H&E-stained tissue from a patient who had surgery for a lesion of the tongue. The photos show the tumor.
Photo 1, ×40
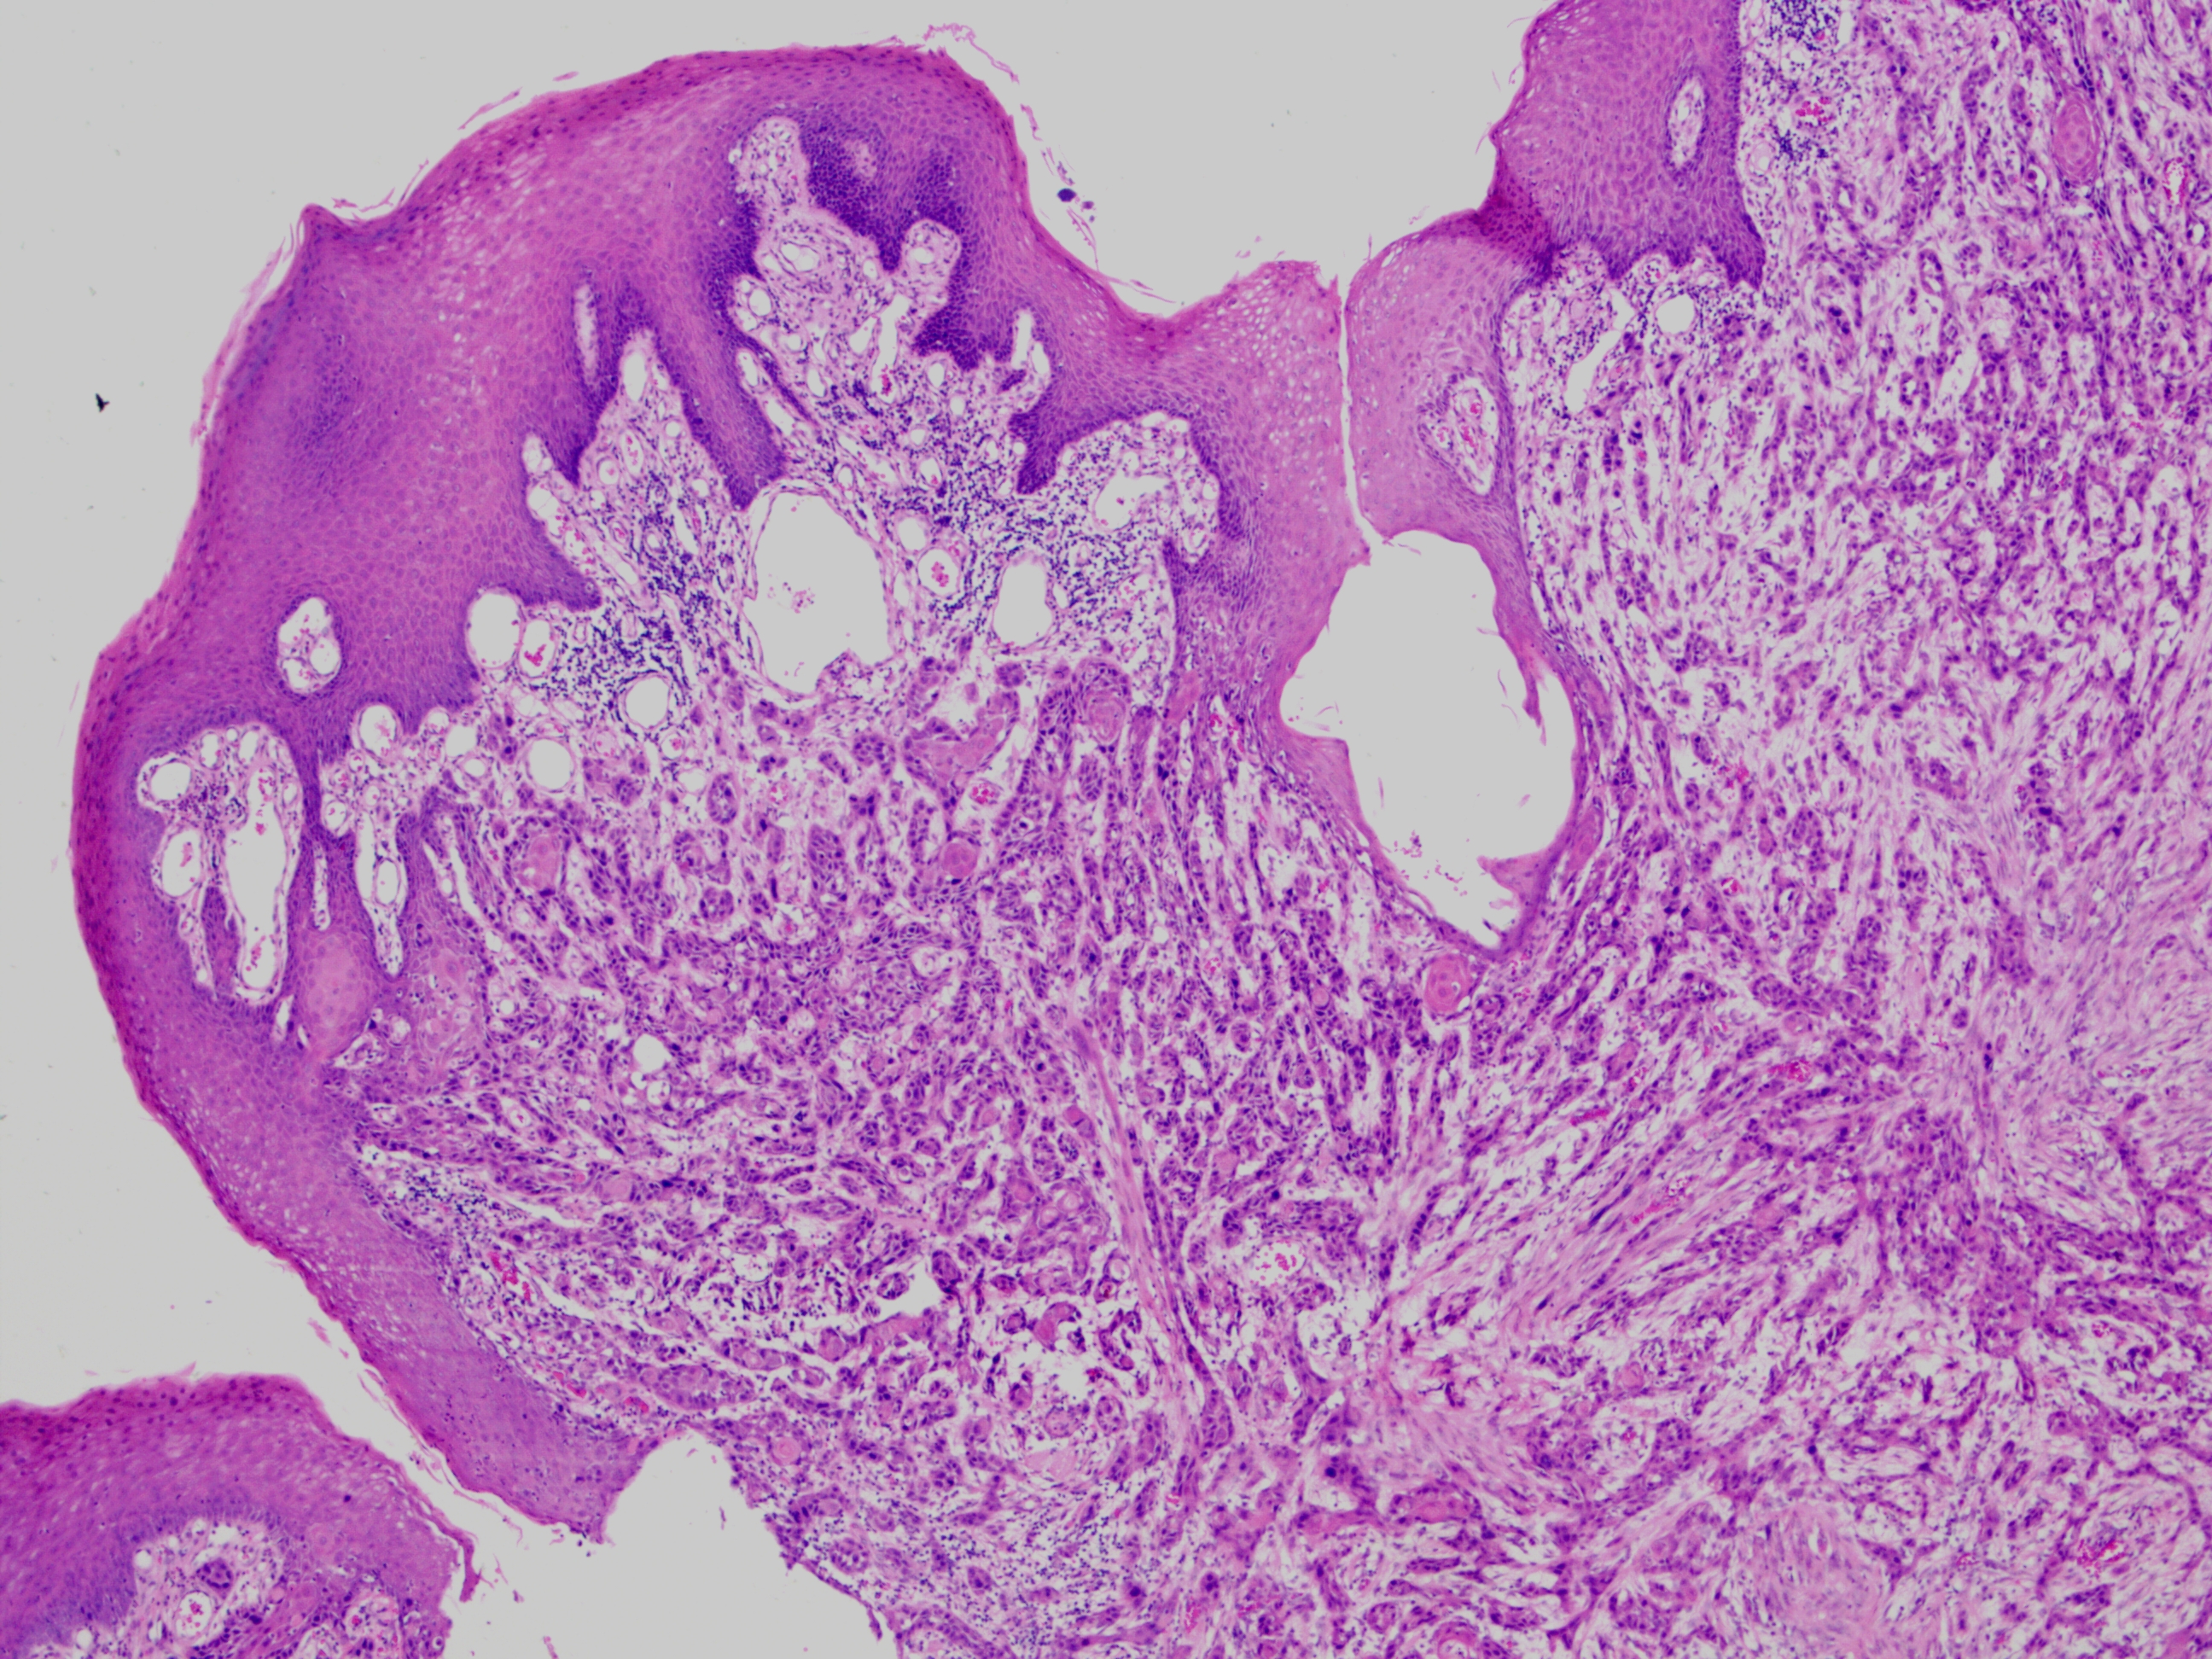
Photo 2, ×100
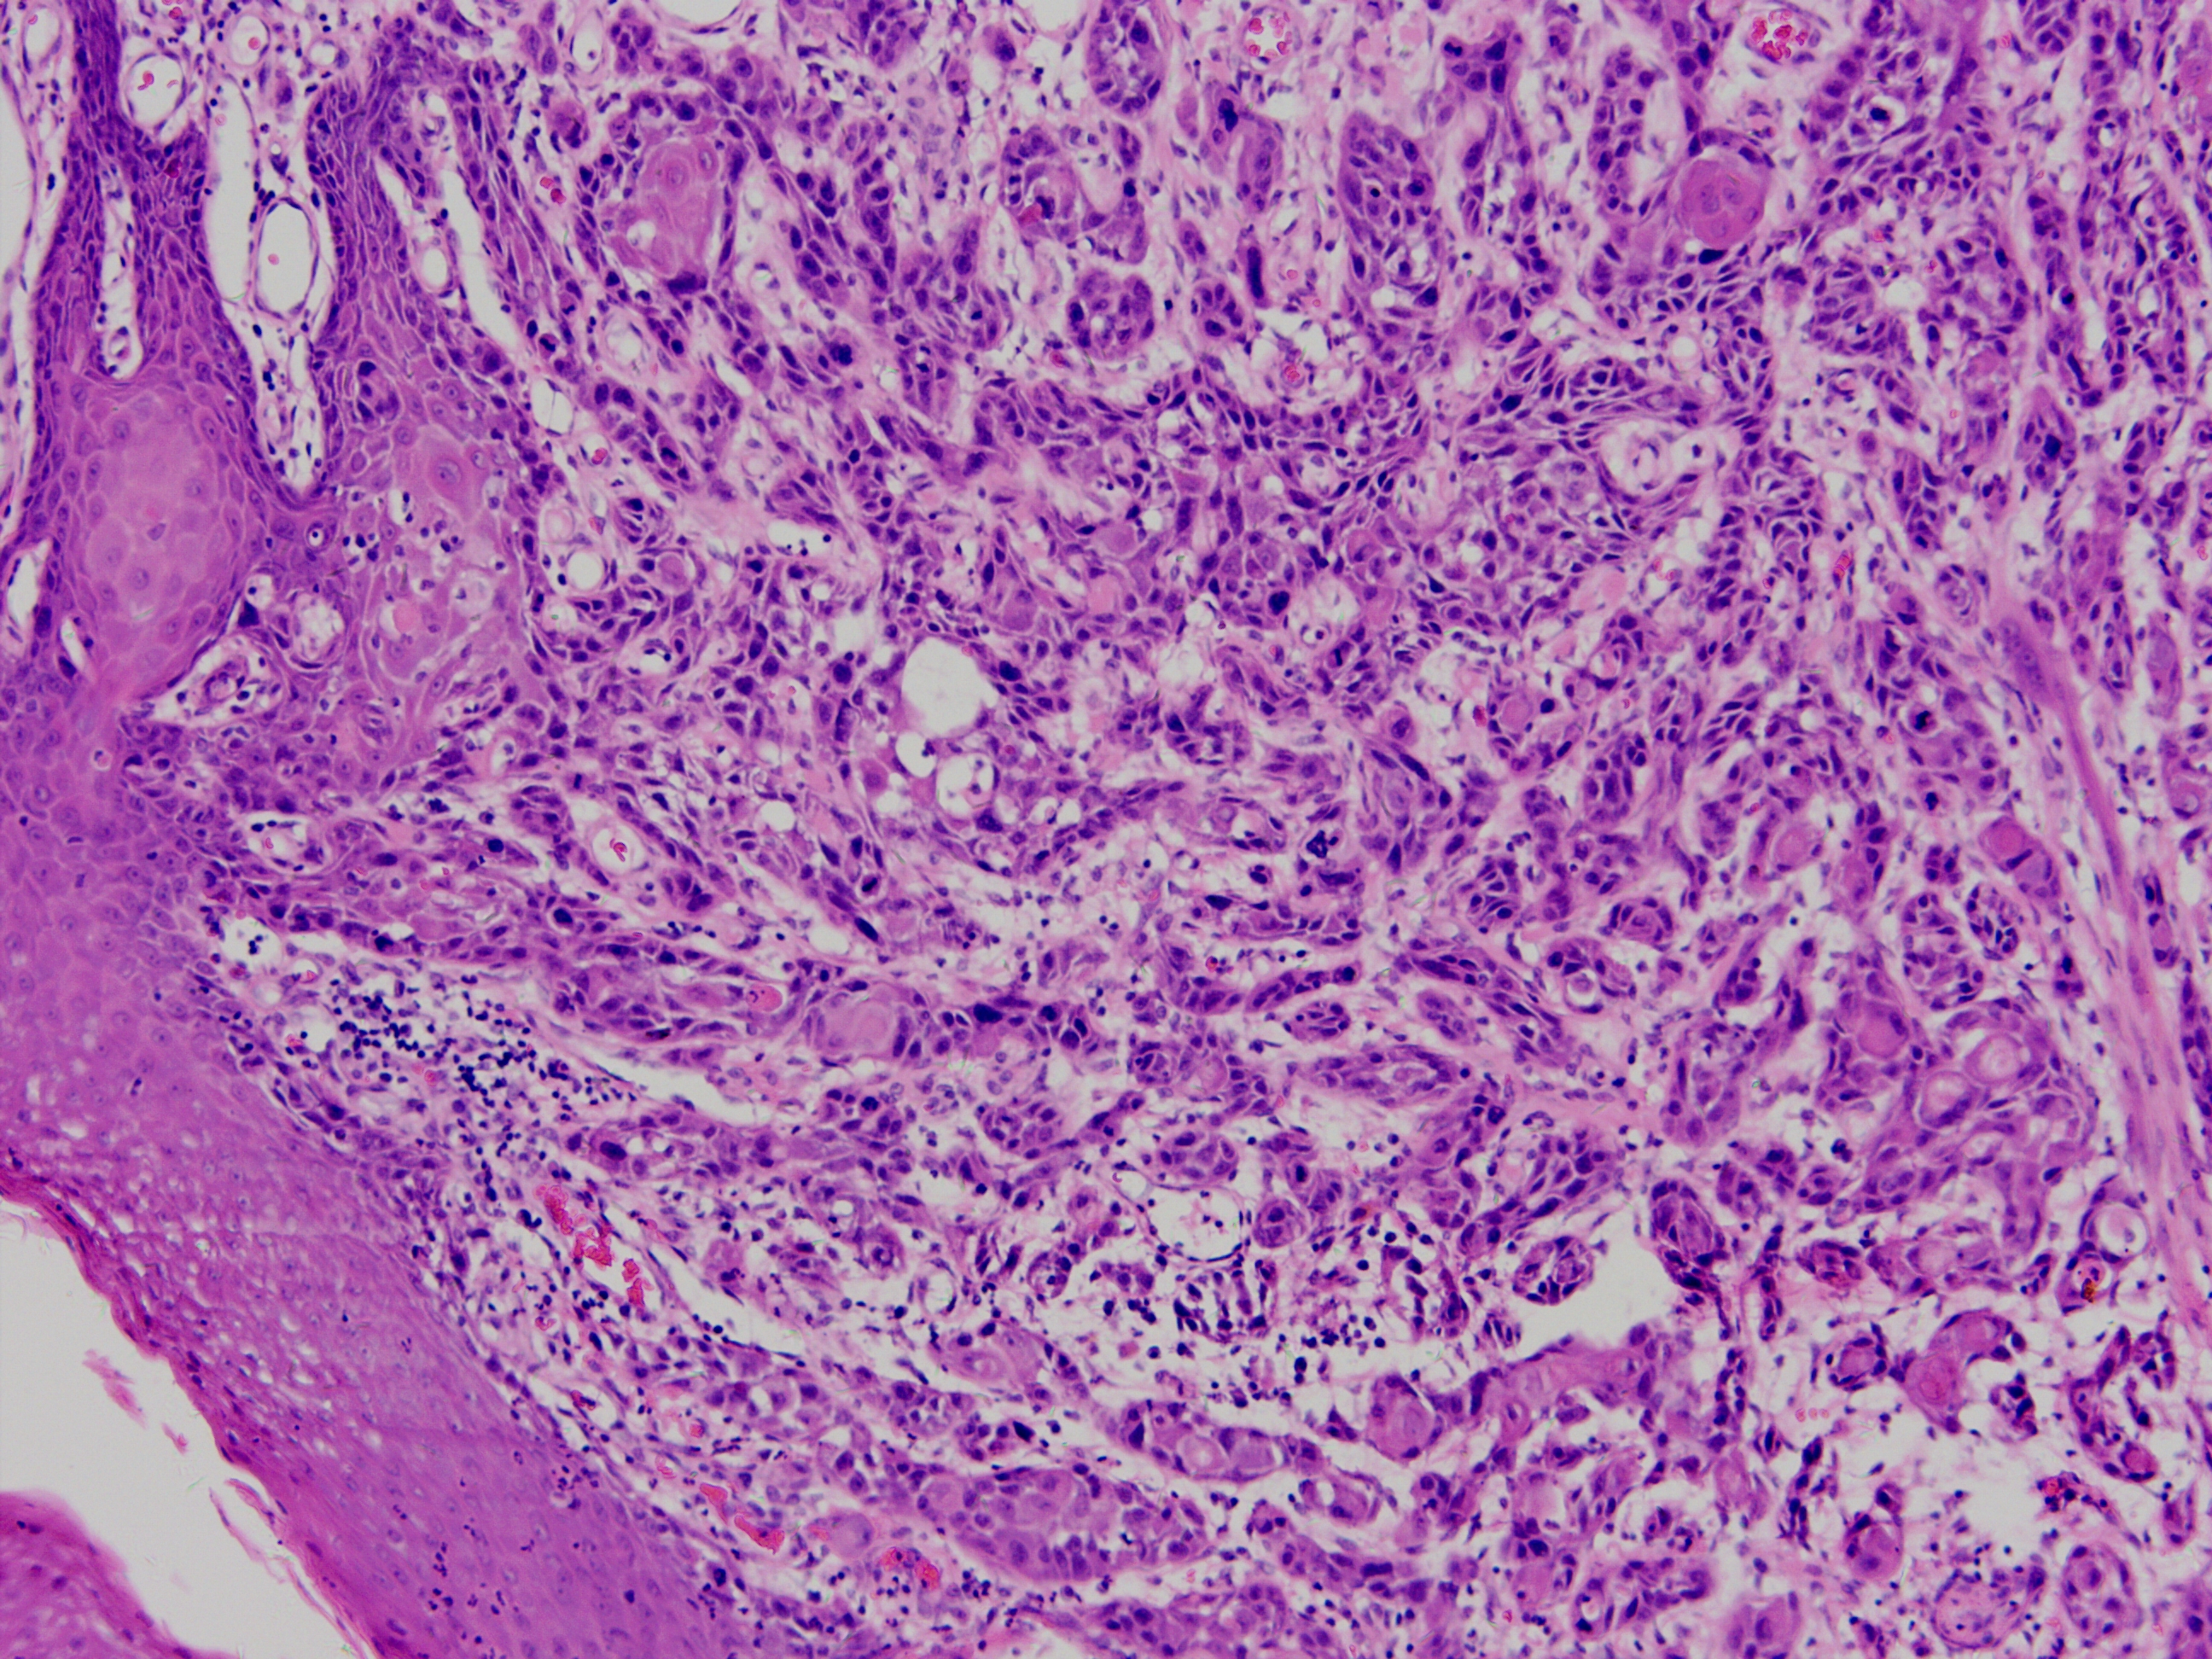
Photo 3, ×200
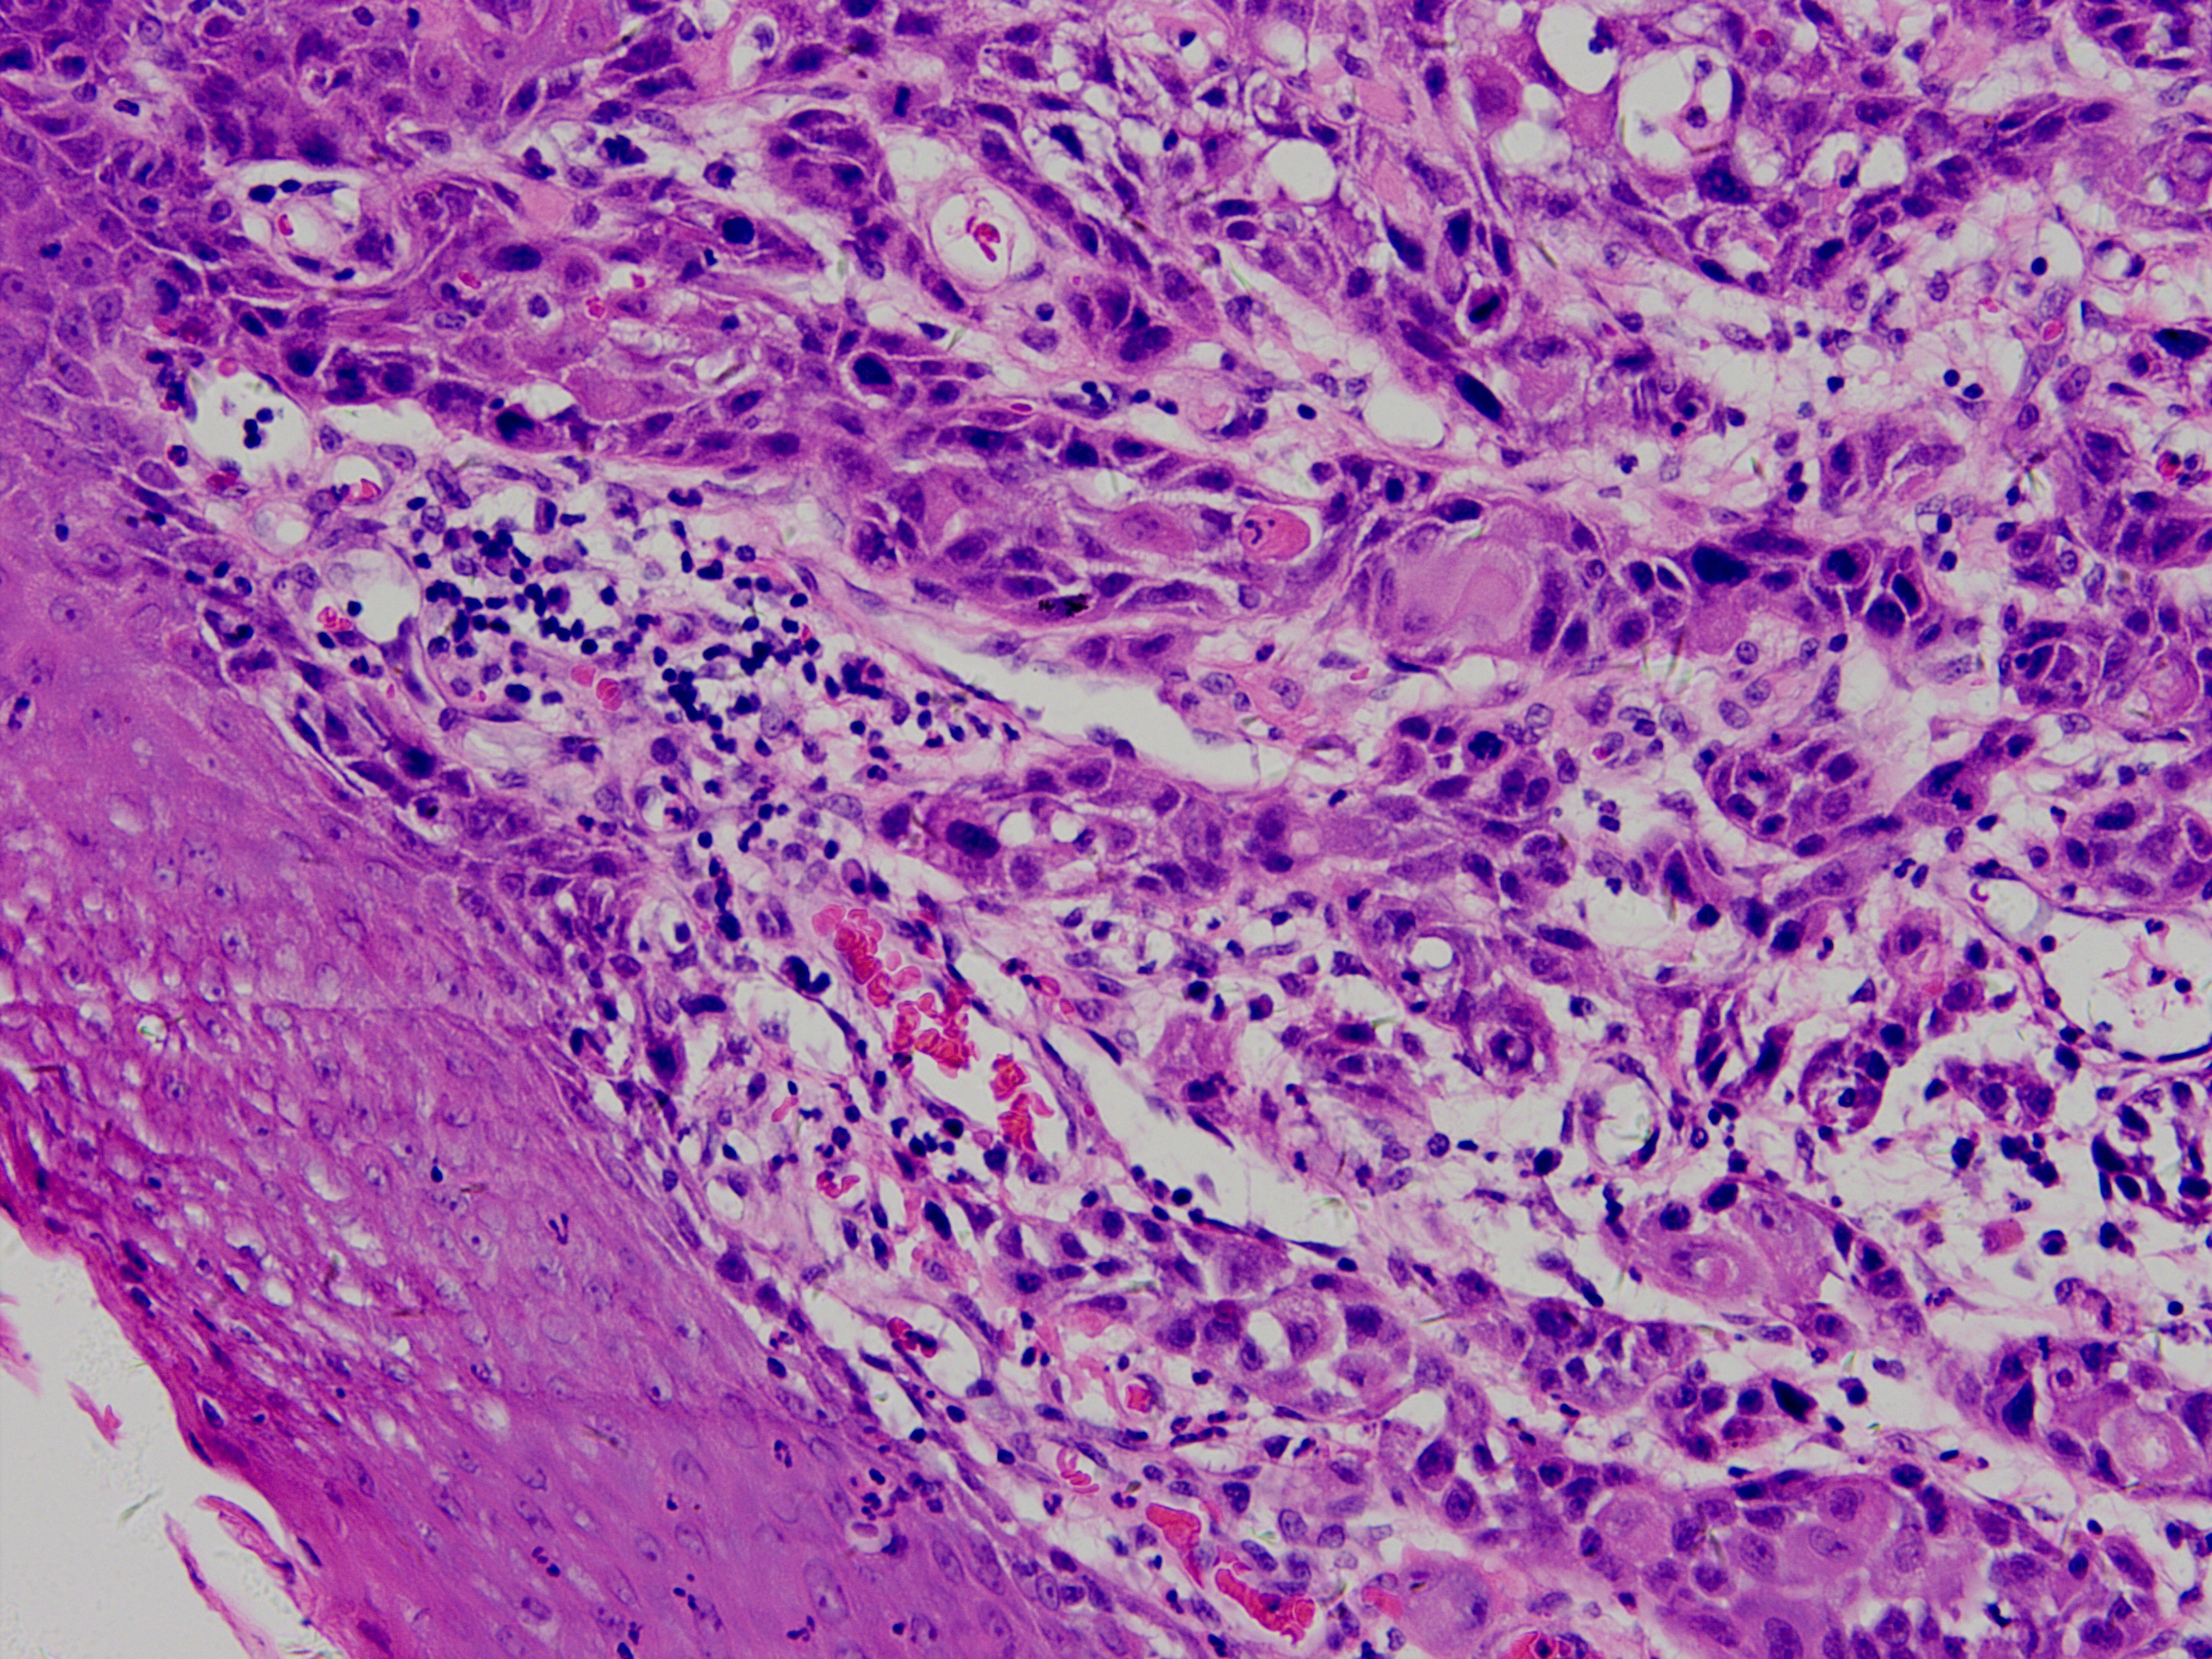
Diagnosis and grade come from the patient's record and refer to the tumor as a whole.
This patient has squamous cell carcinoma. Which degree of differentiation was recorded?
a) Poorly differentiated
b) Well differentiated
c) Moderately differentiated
Moderately differentiated (option c).